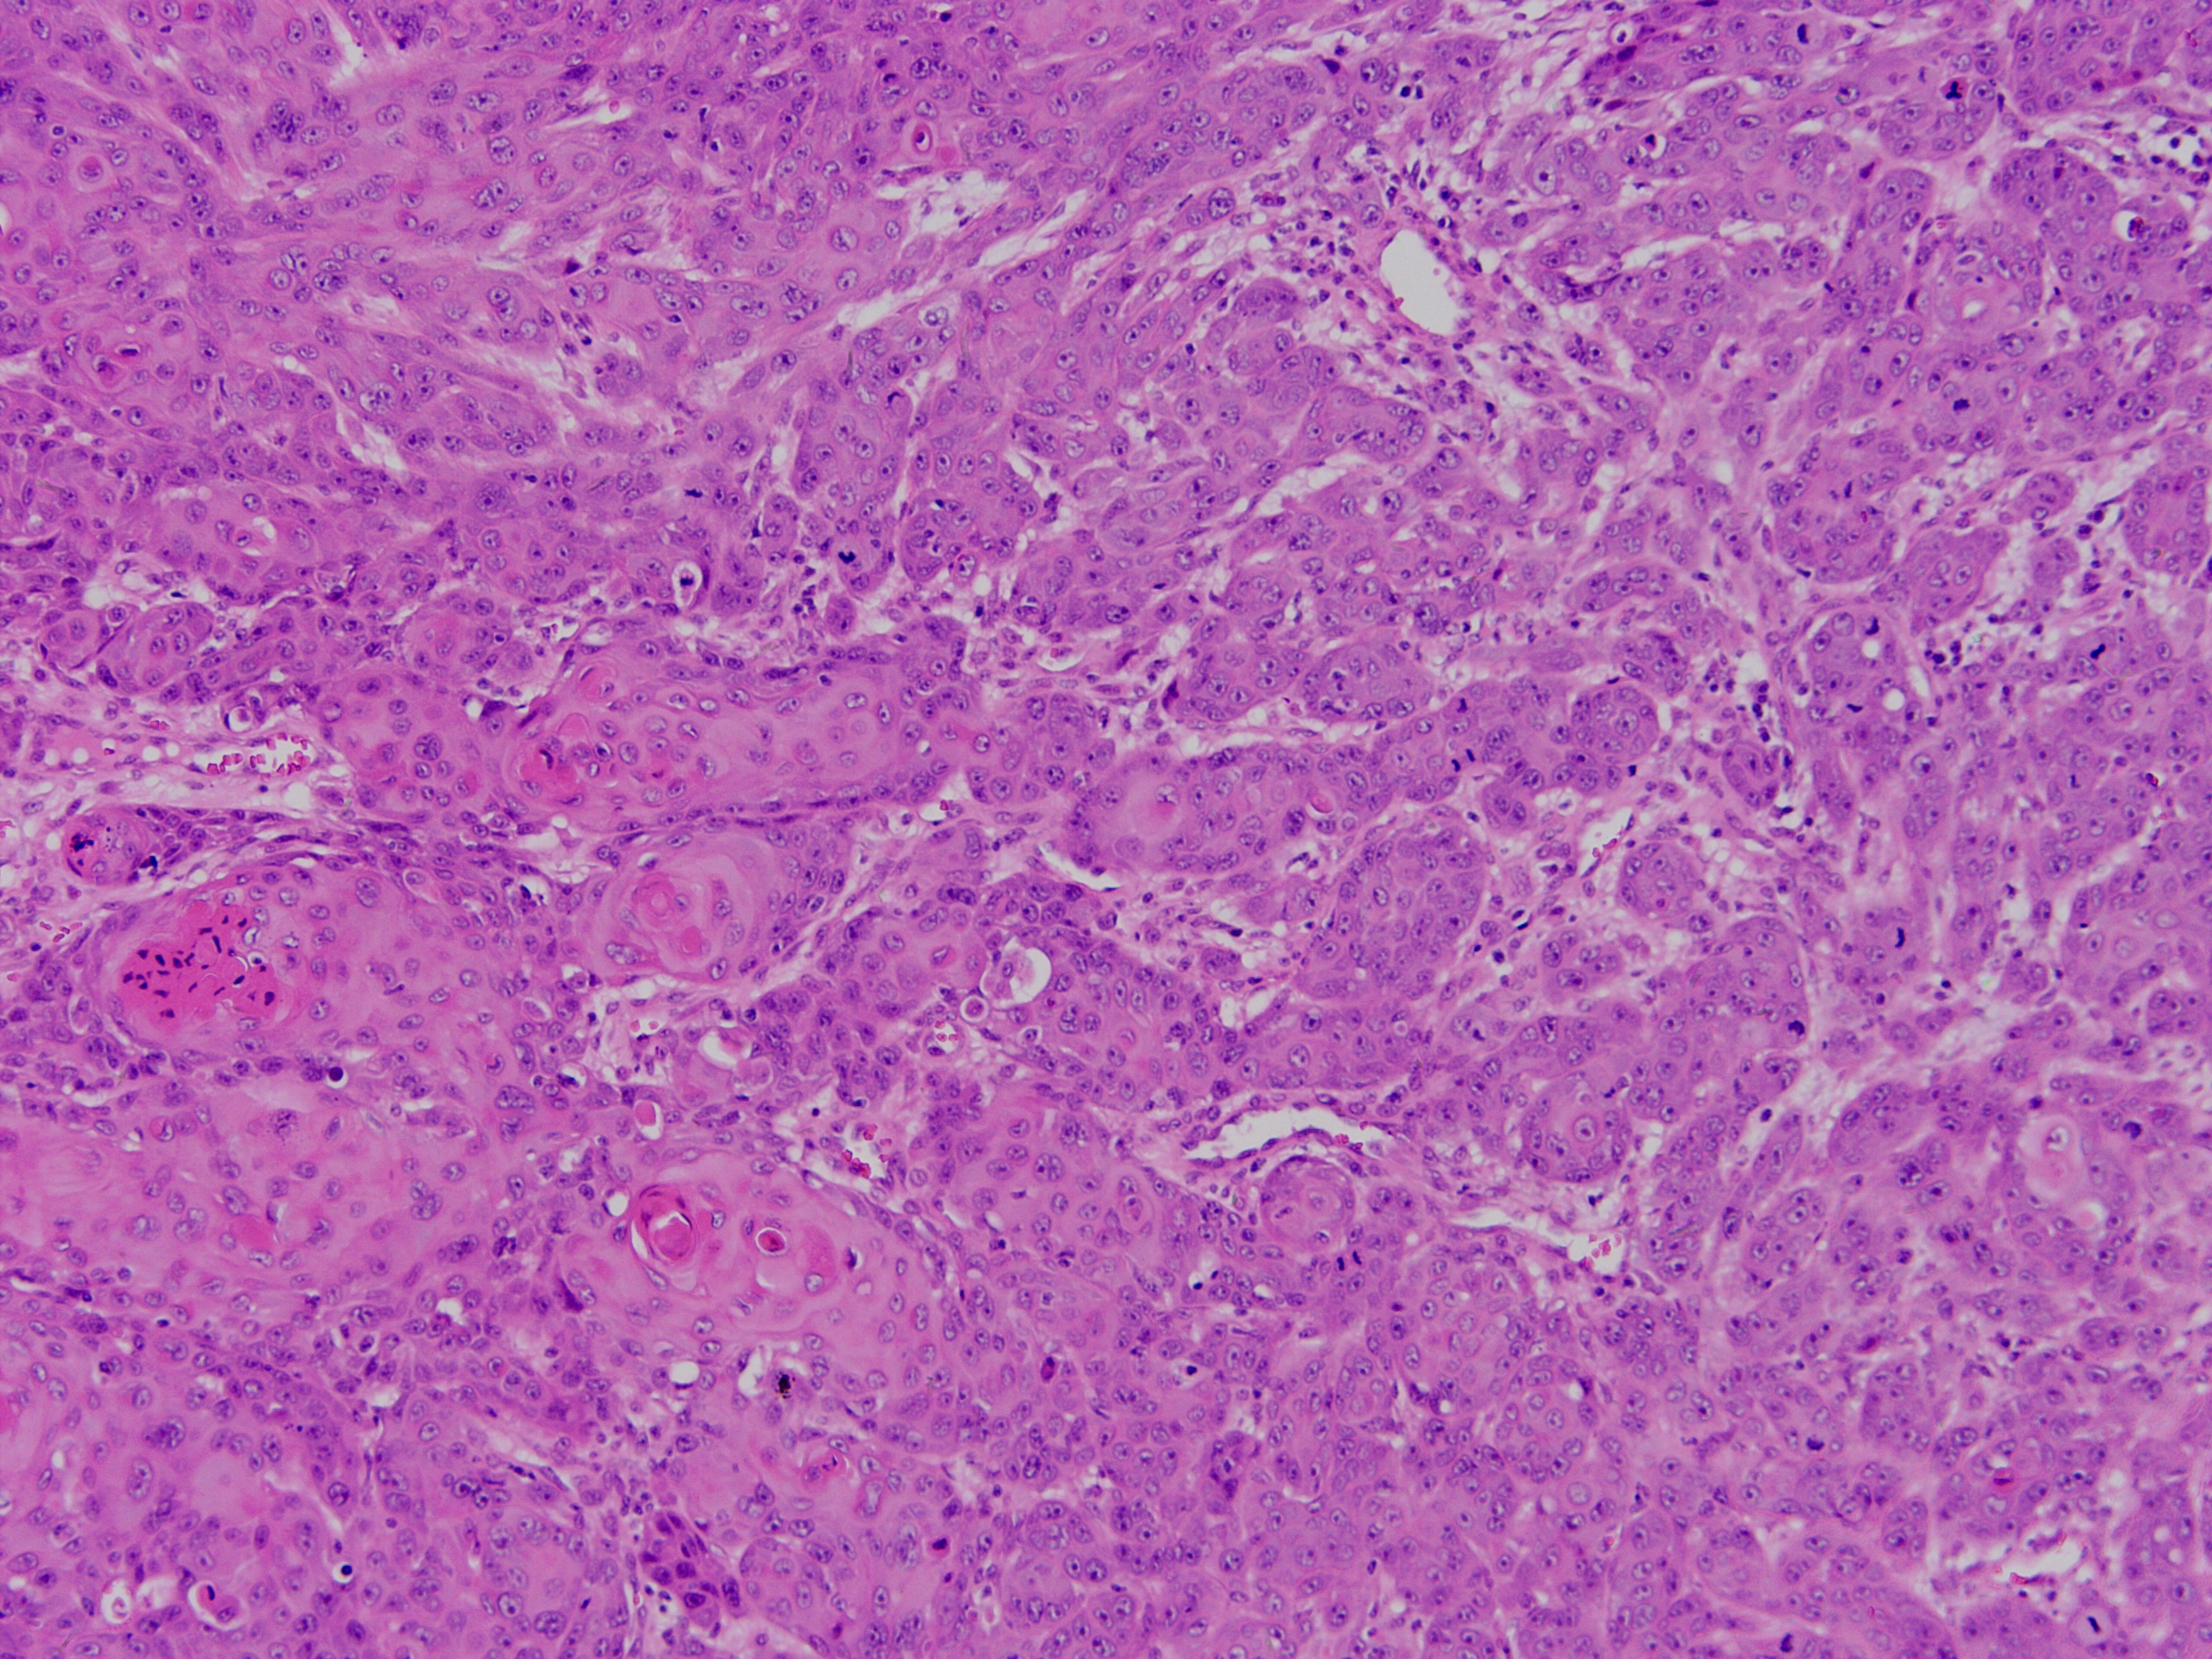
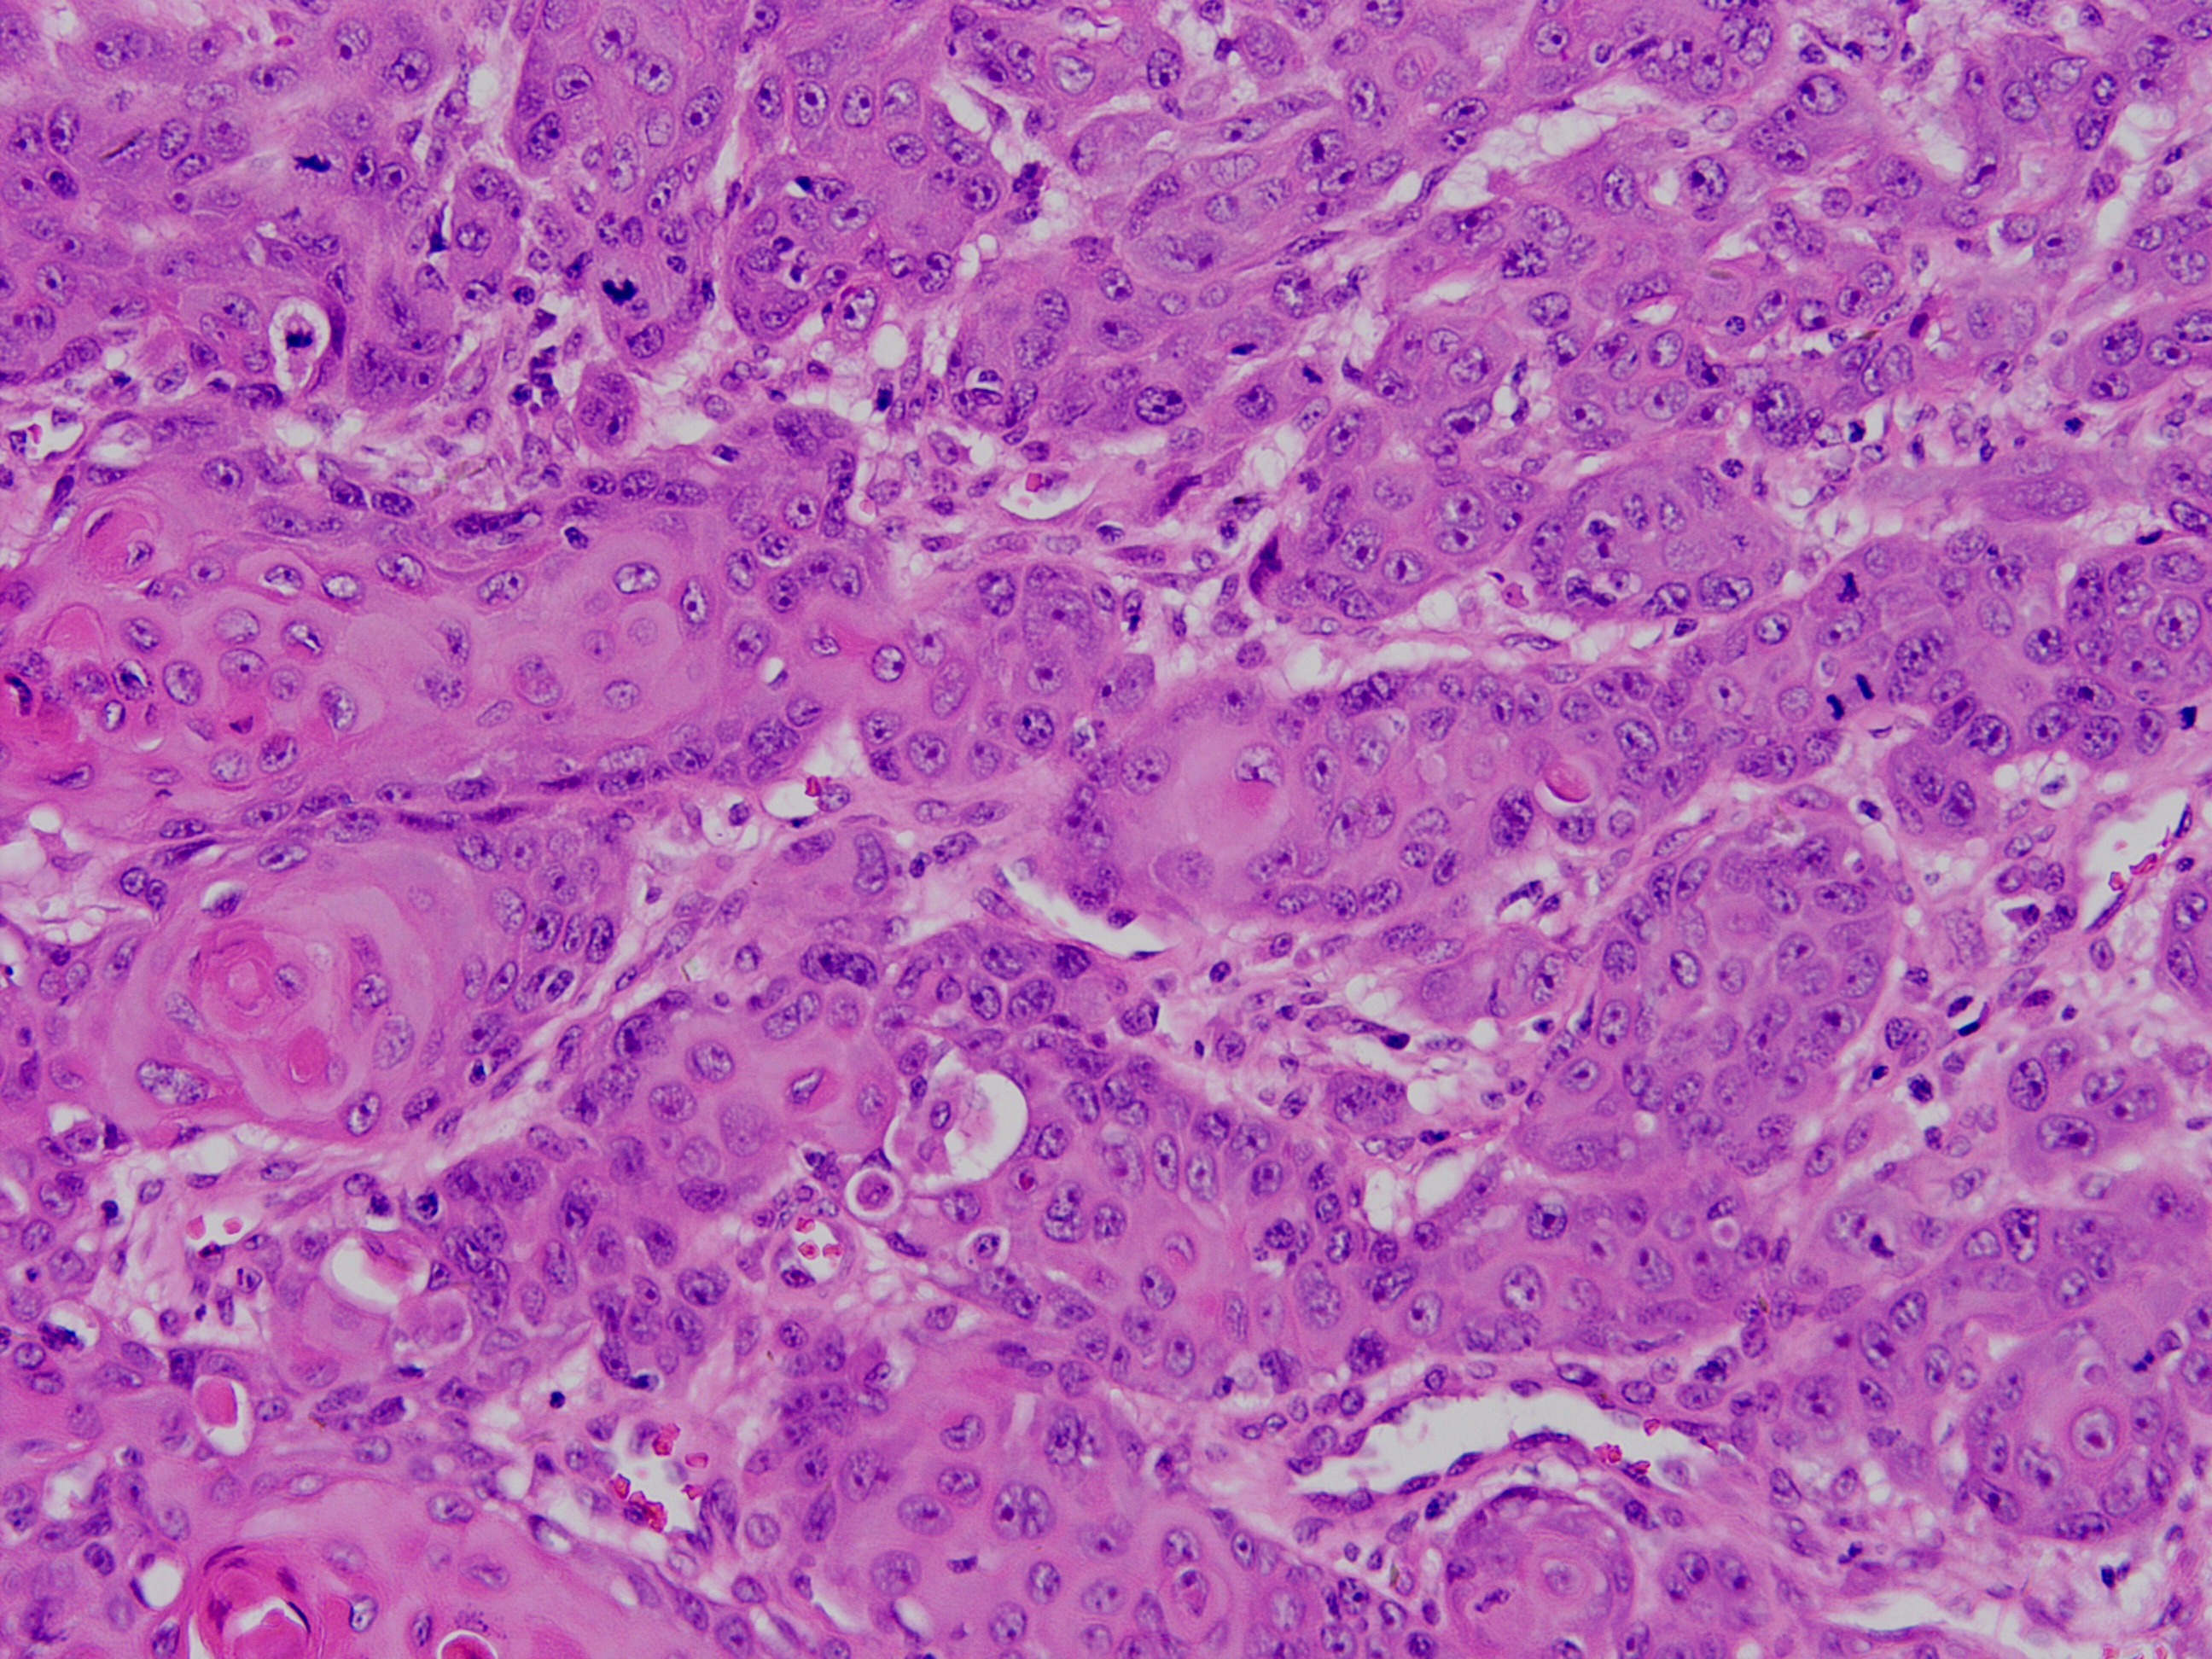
Paraffin section from the gingiva or jaw, H&E: two microscope photos from the center of the lesion.
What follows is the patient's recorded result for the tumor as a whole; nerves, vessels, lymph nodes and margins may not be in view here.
The tumor was diagnosed as squamous cell carcinoma, moderately differentiated. The record also documents perineural invasion (PNI) and metastasis to head and neck lymph nodes. The record does not list vascular invasion. The record gives the surgical margin as clear of tumor.